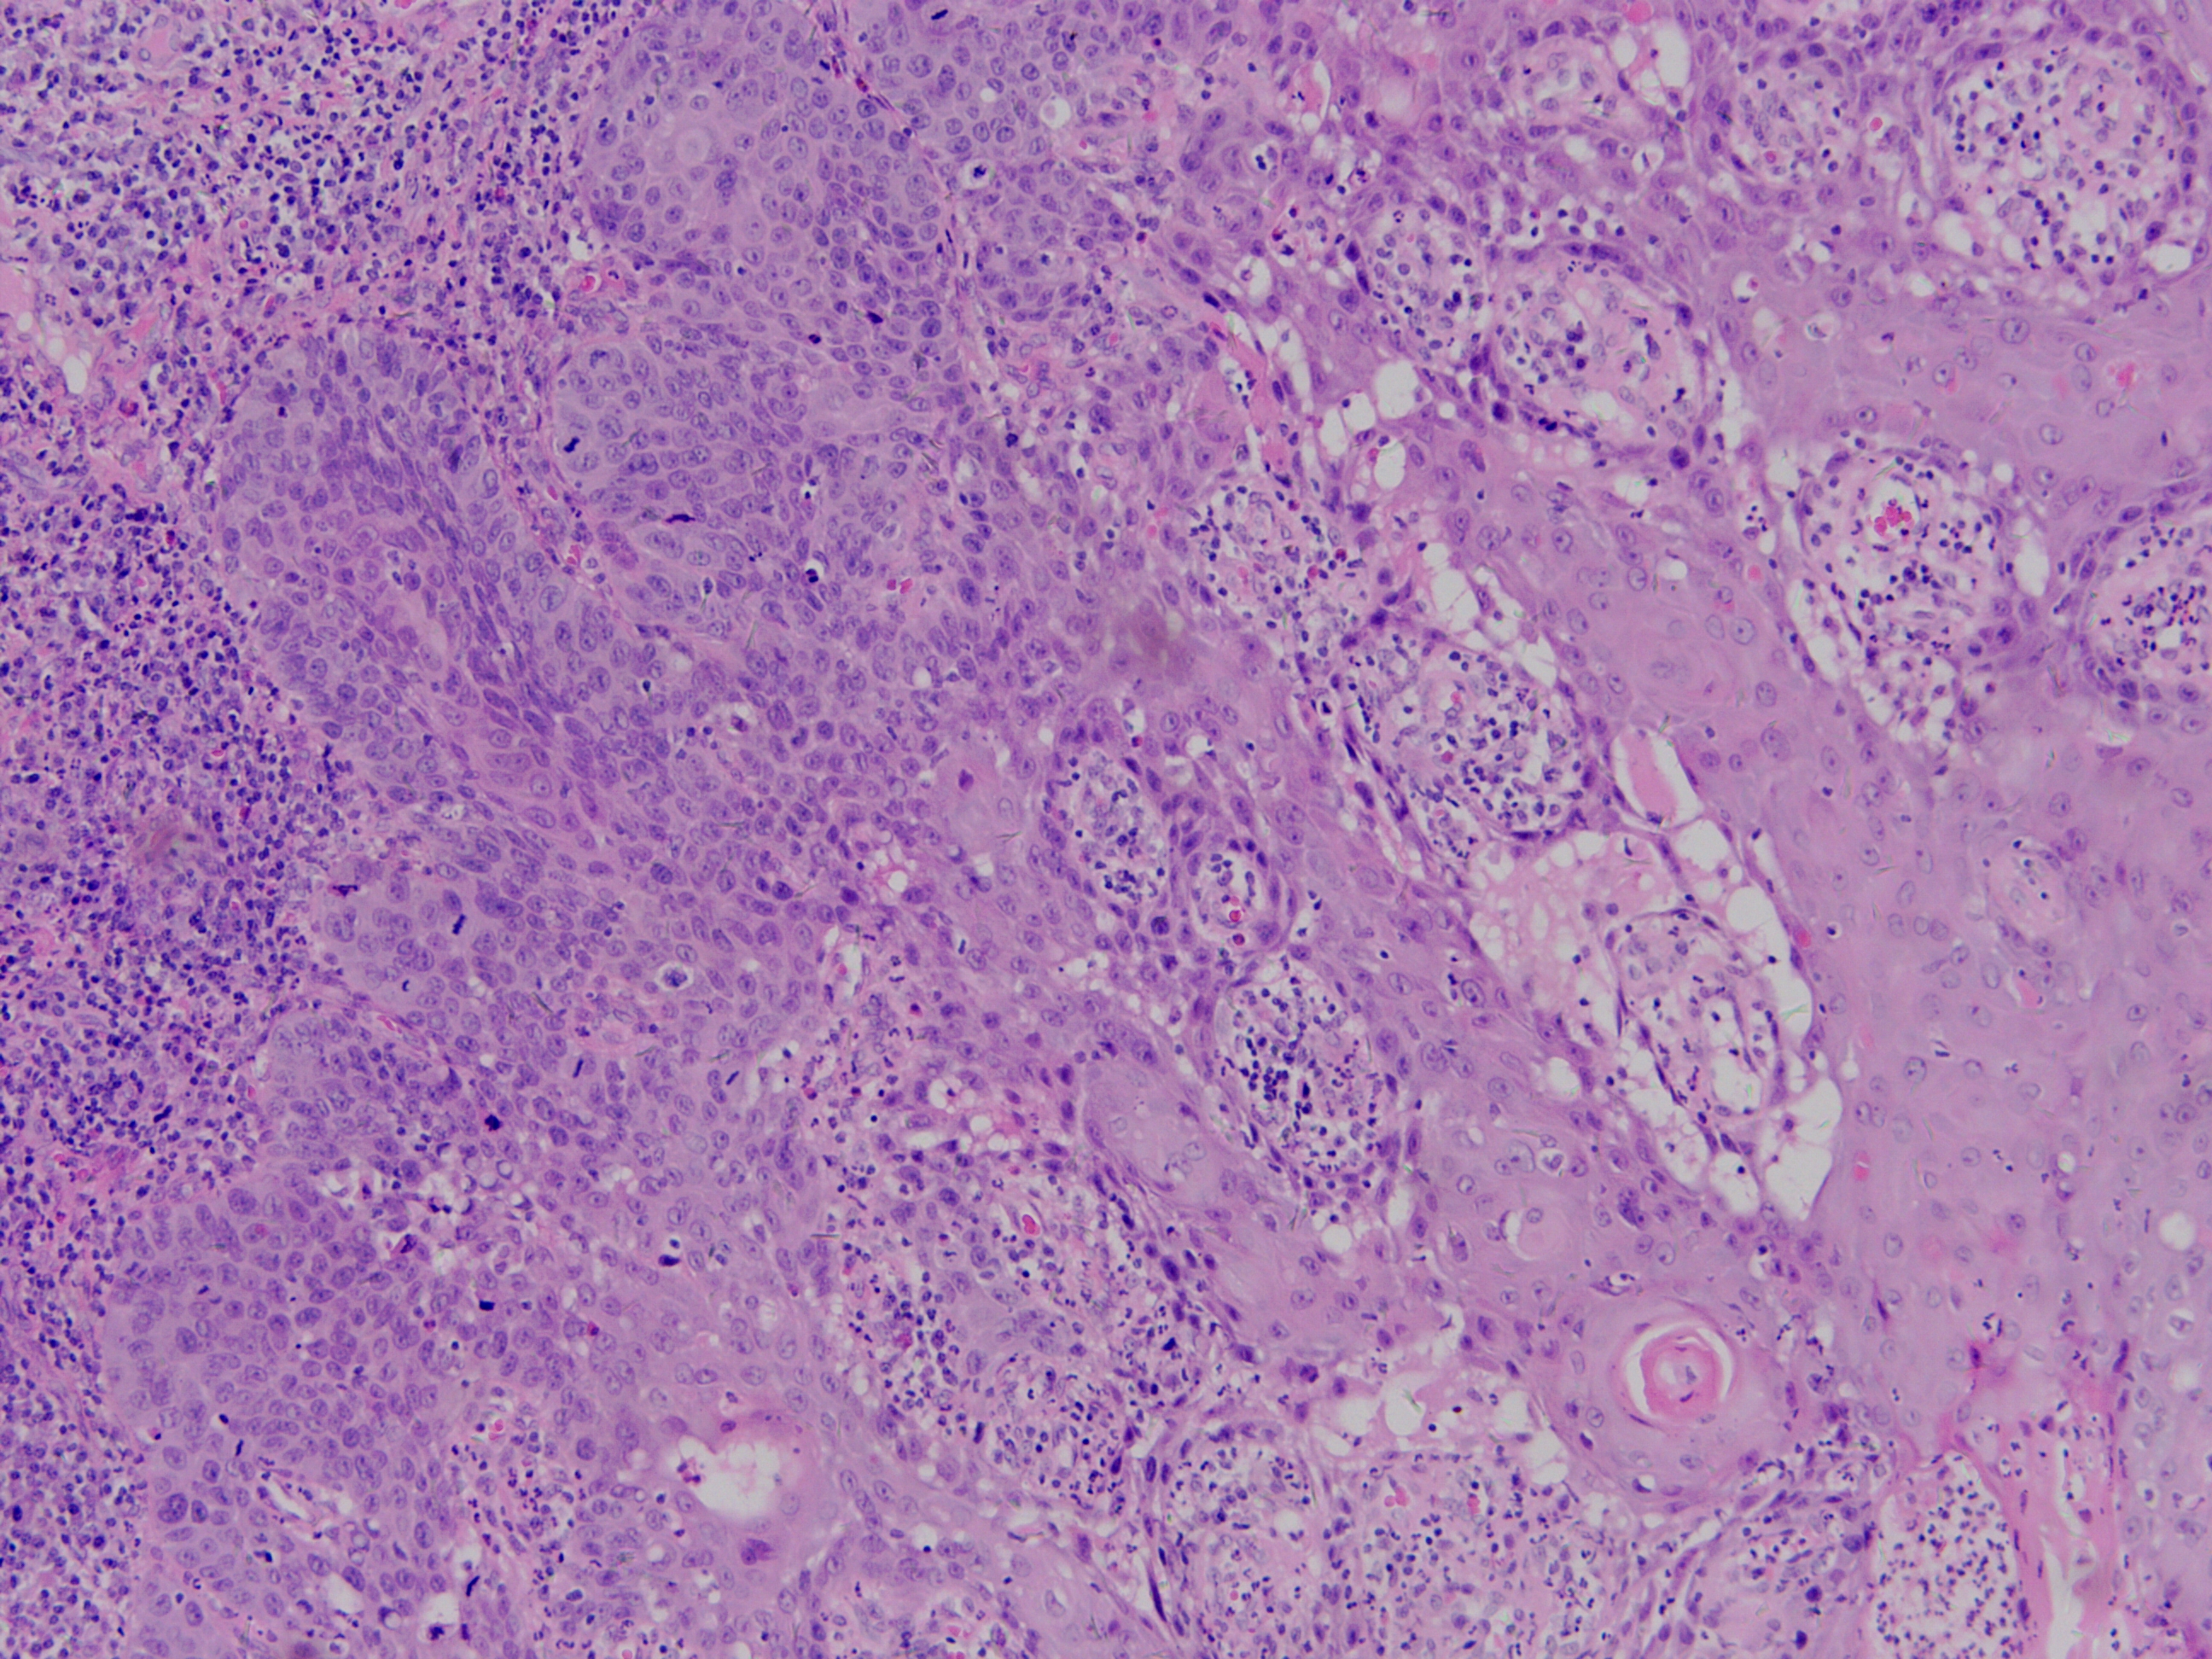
View 1: original magnification x100.
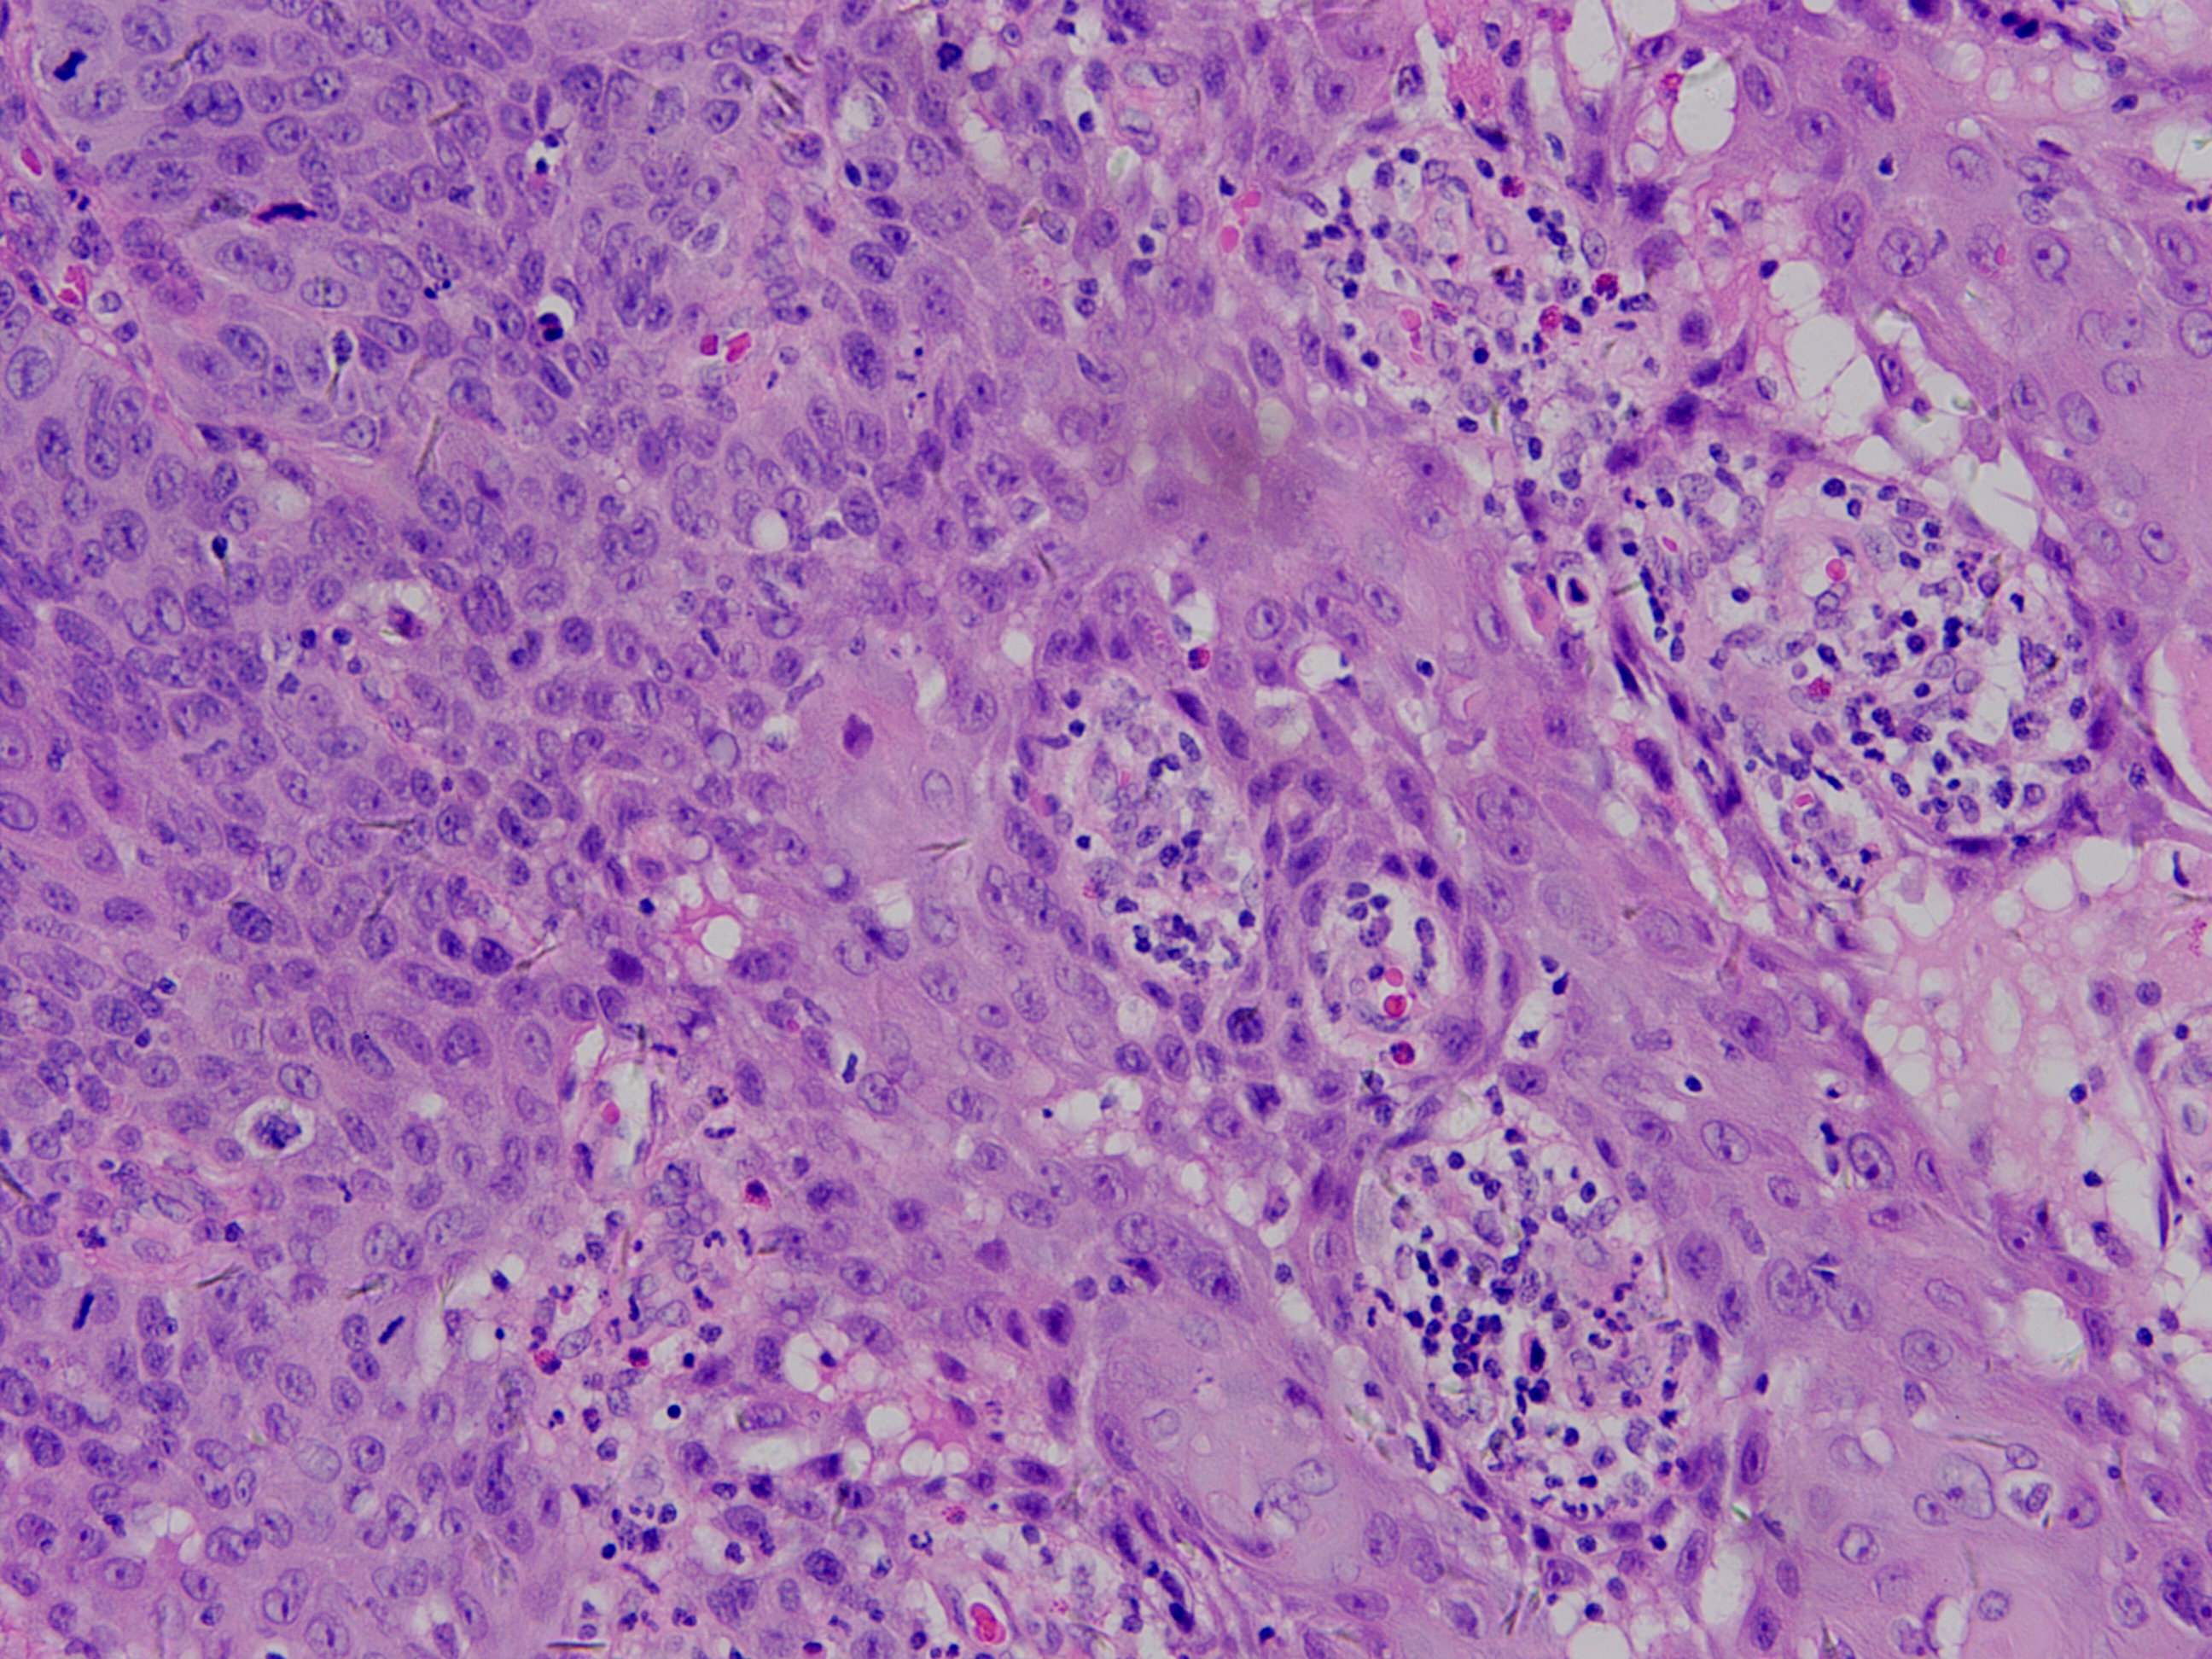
View 2: original magnification x200.
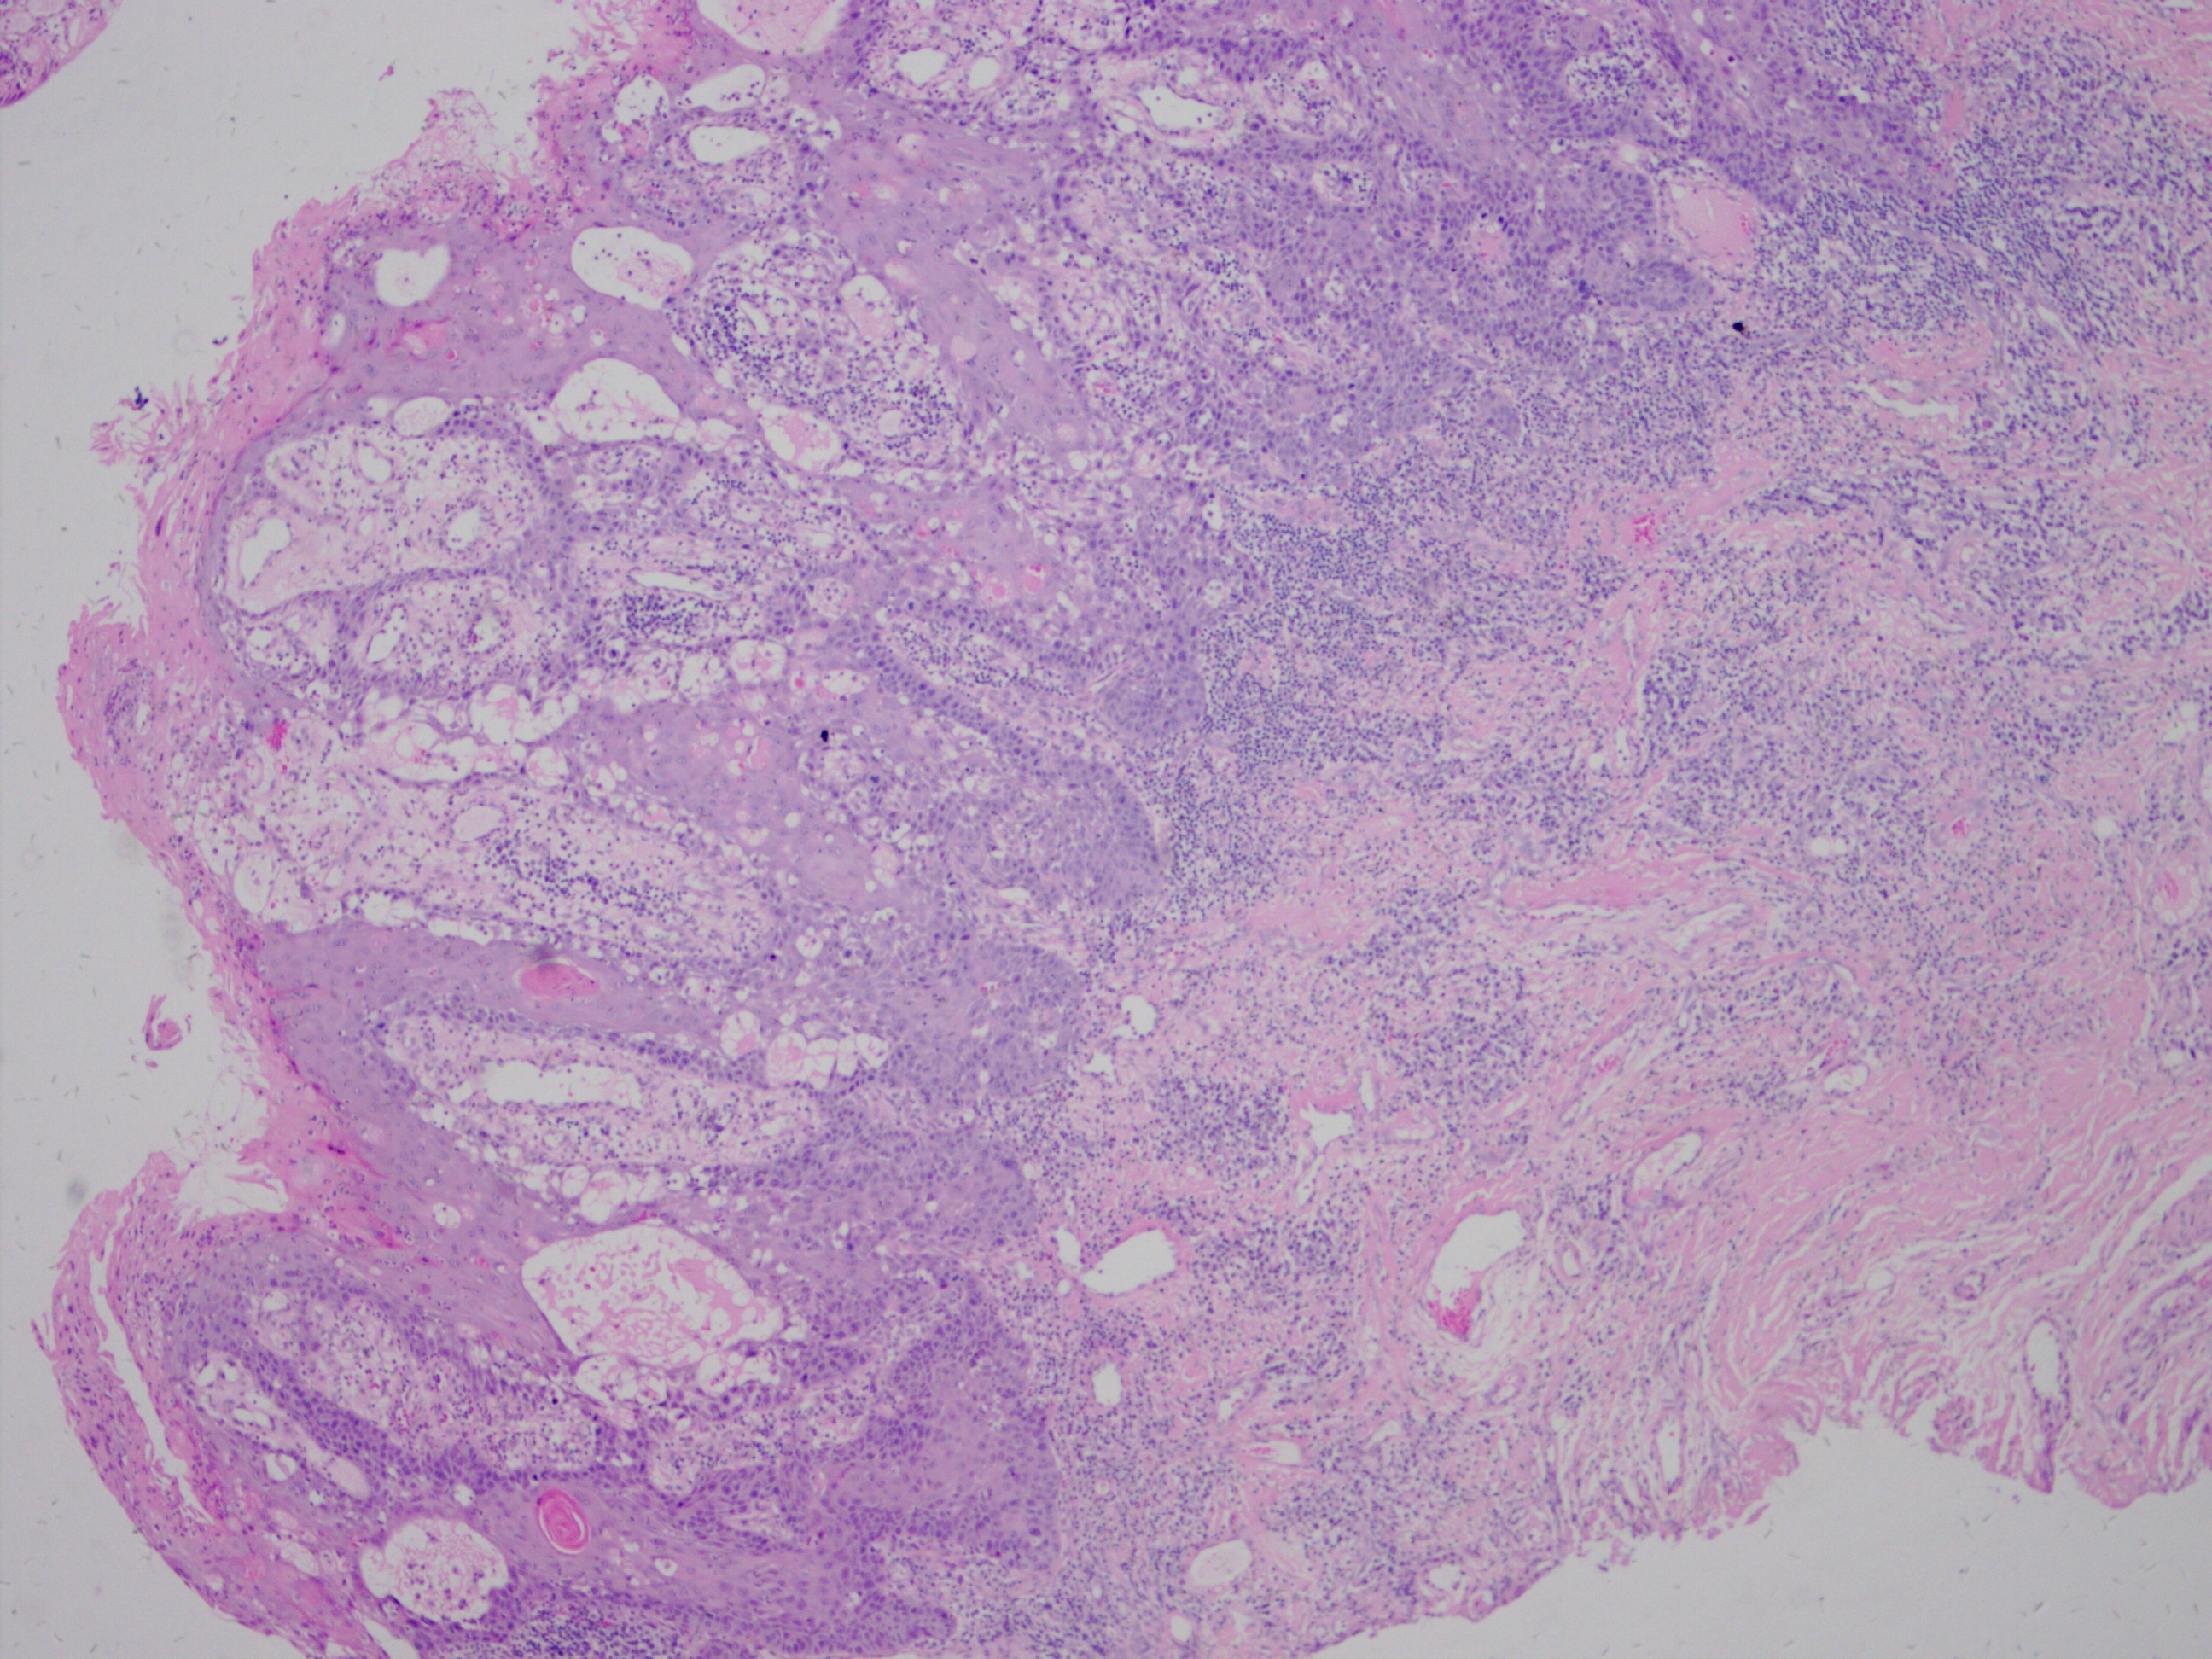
H&E section from the tongue showing the tumor core.
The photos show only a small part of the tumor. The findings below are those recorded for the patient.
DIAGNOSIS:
Moderately differentiated oral squamous cell carcinoma.
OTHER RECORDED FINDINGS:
The record also documents perineural invasion (PNI) and regional lymph node metastasis. The record shows no vascular invasion. The resection margin was involved by tumor.